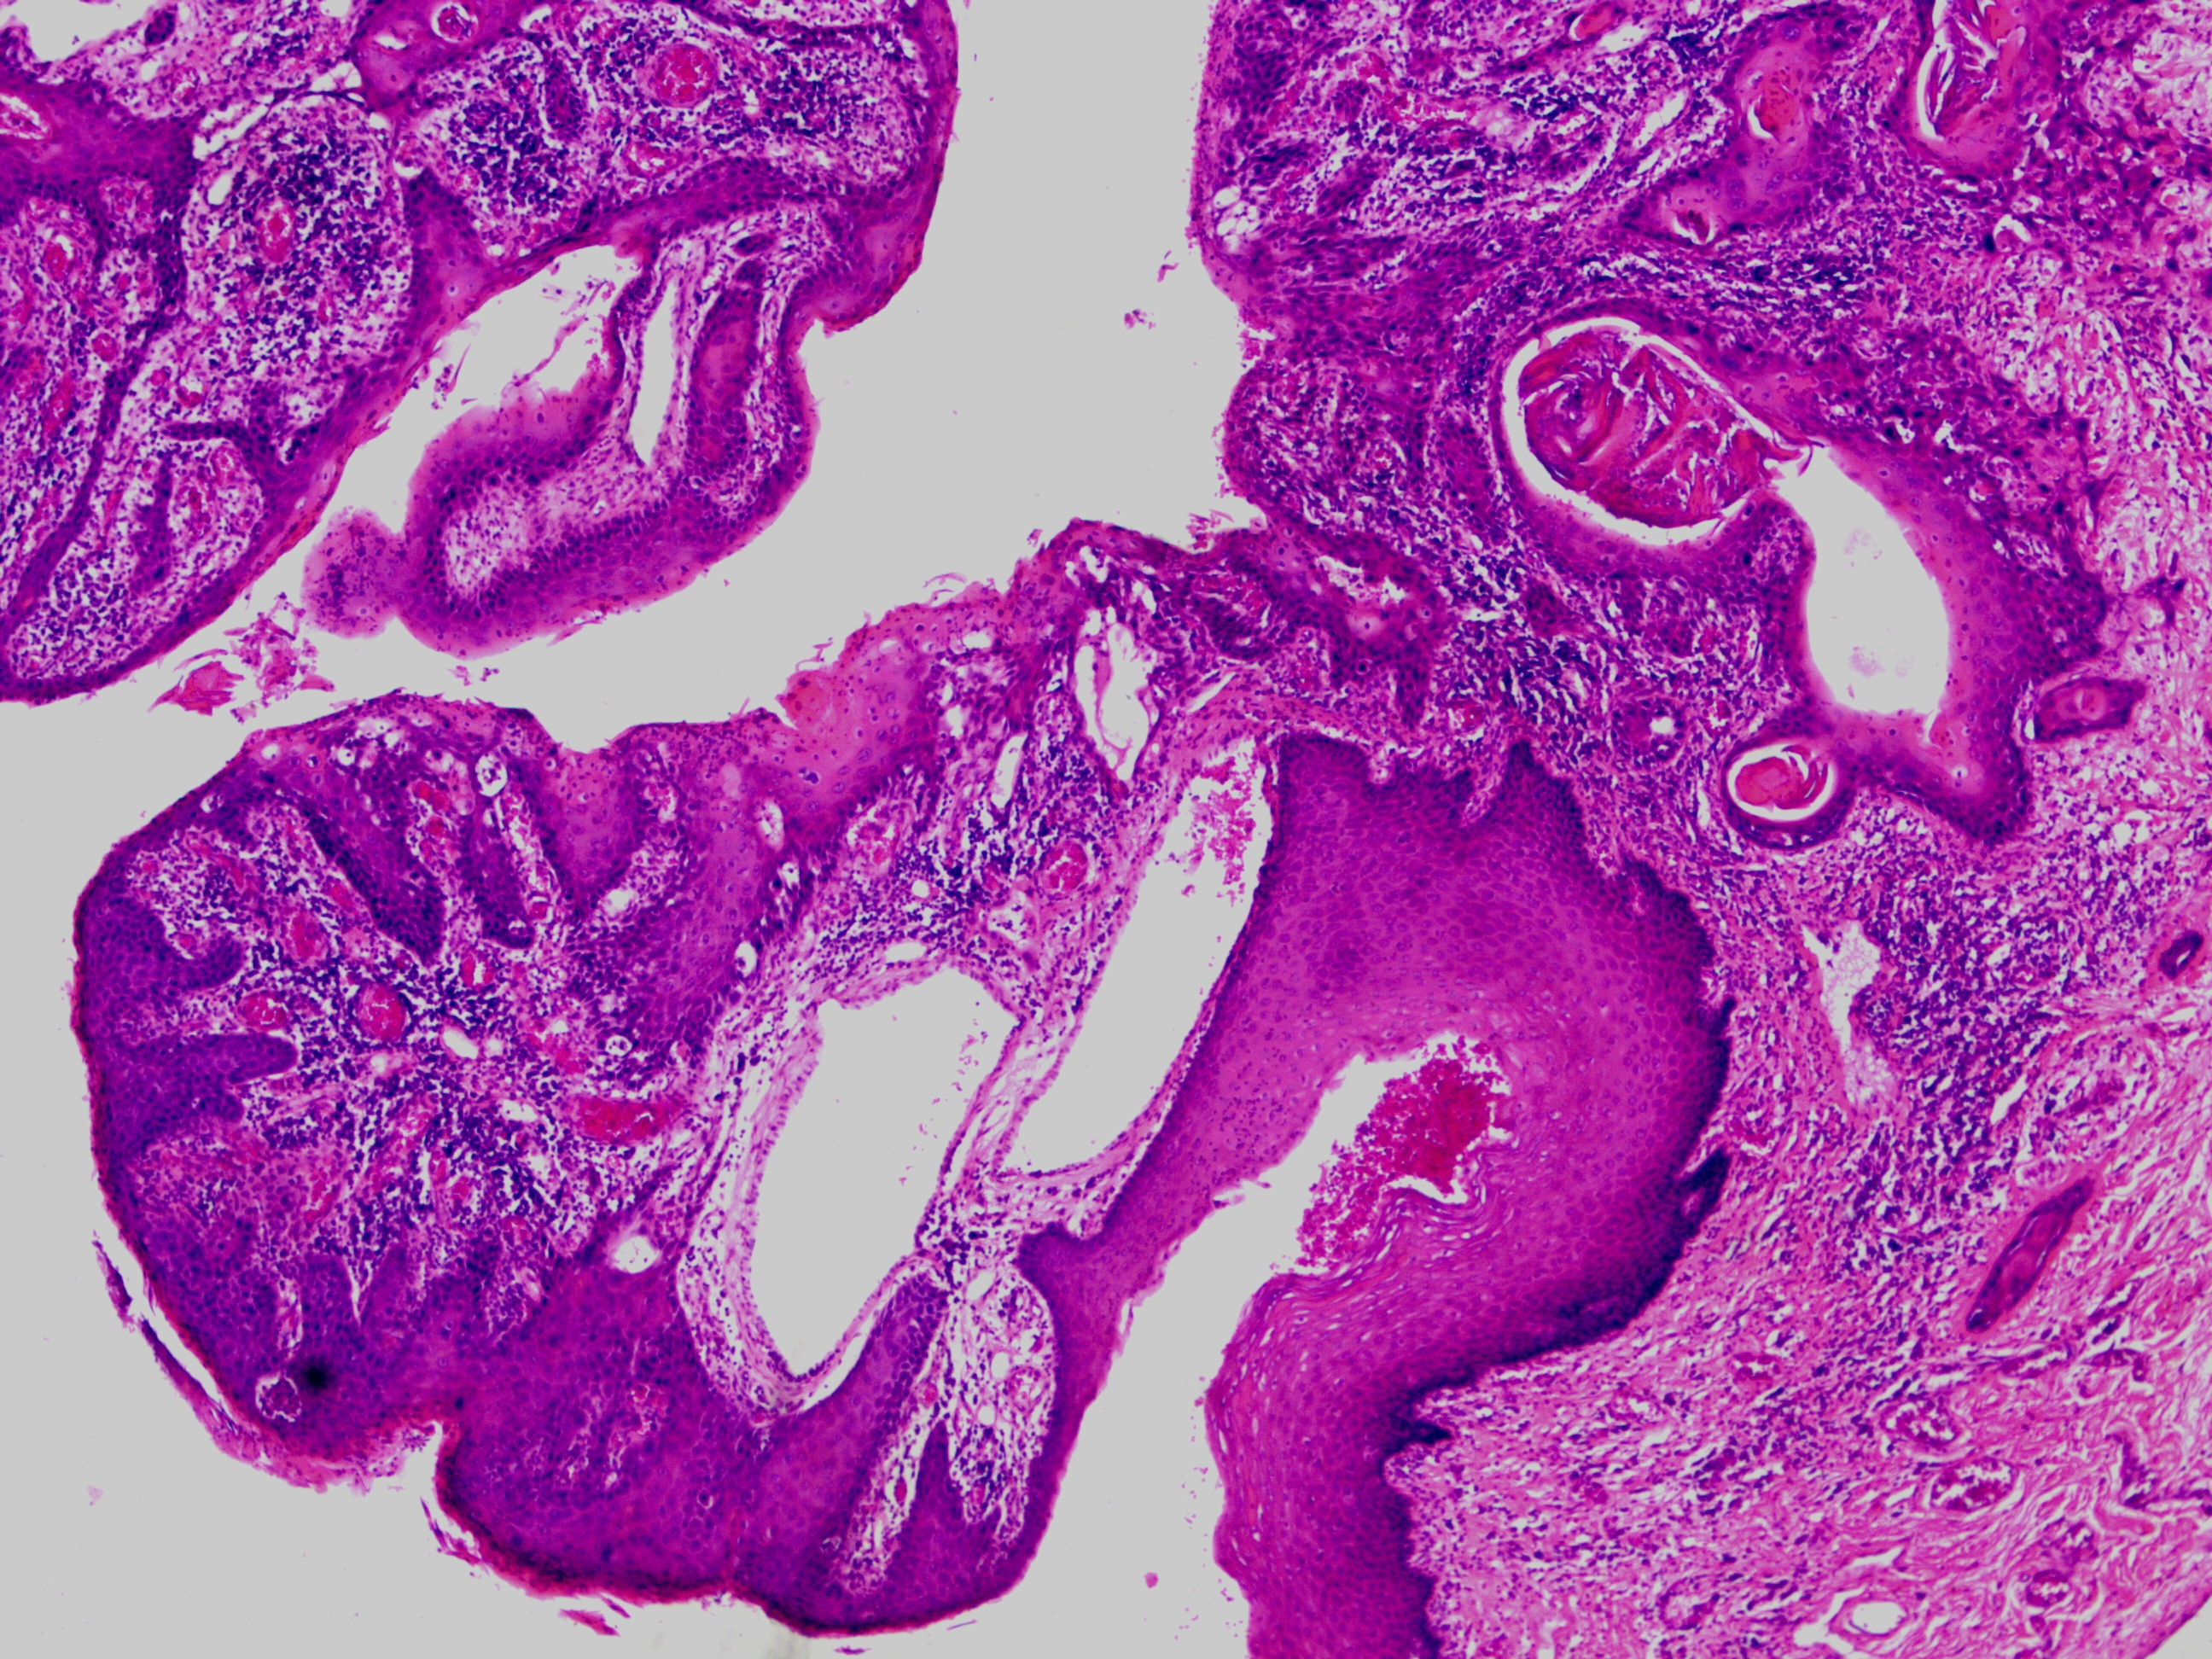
(H&E, 4× objective)
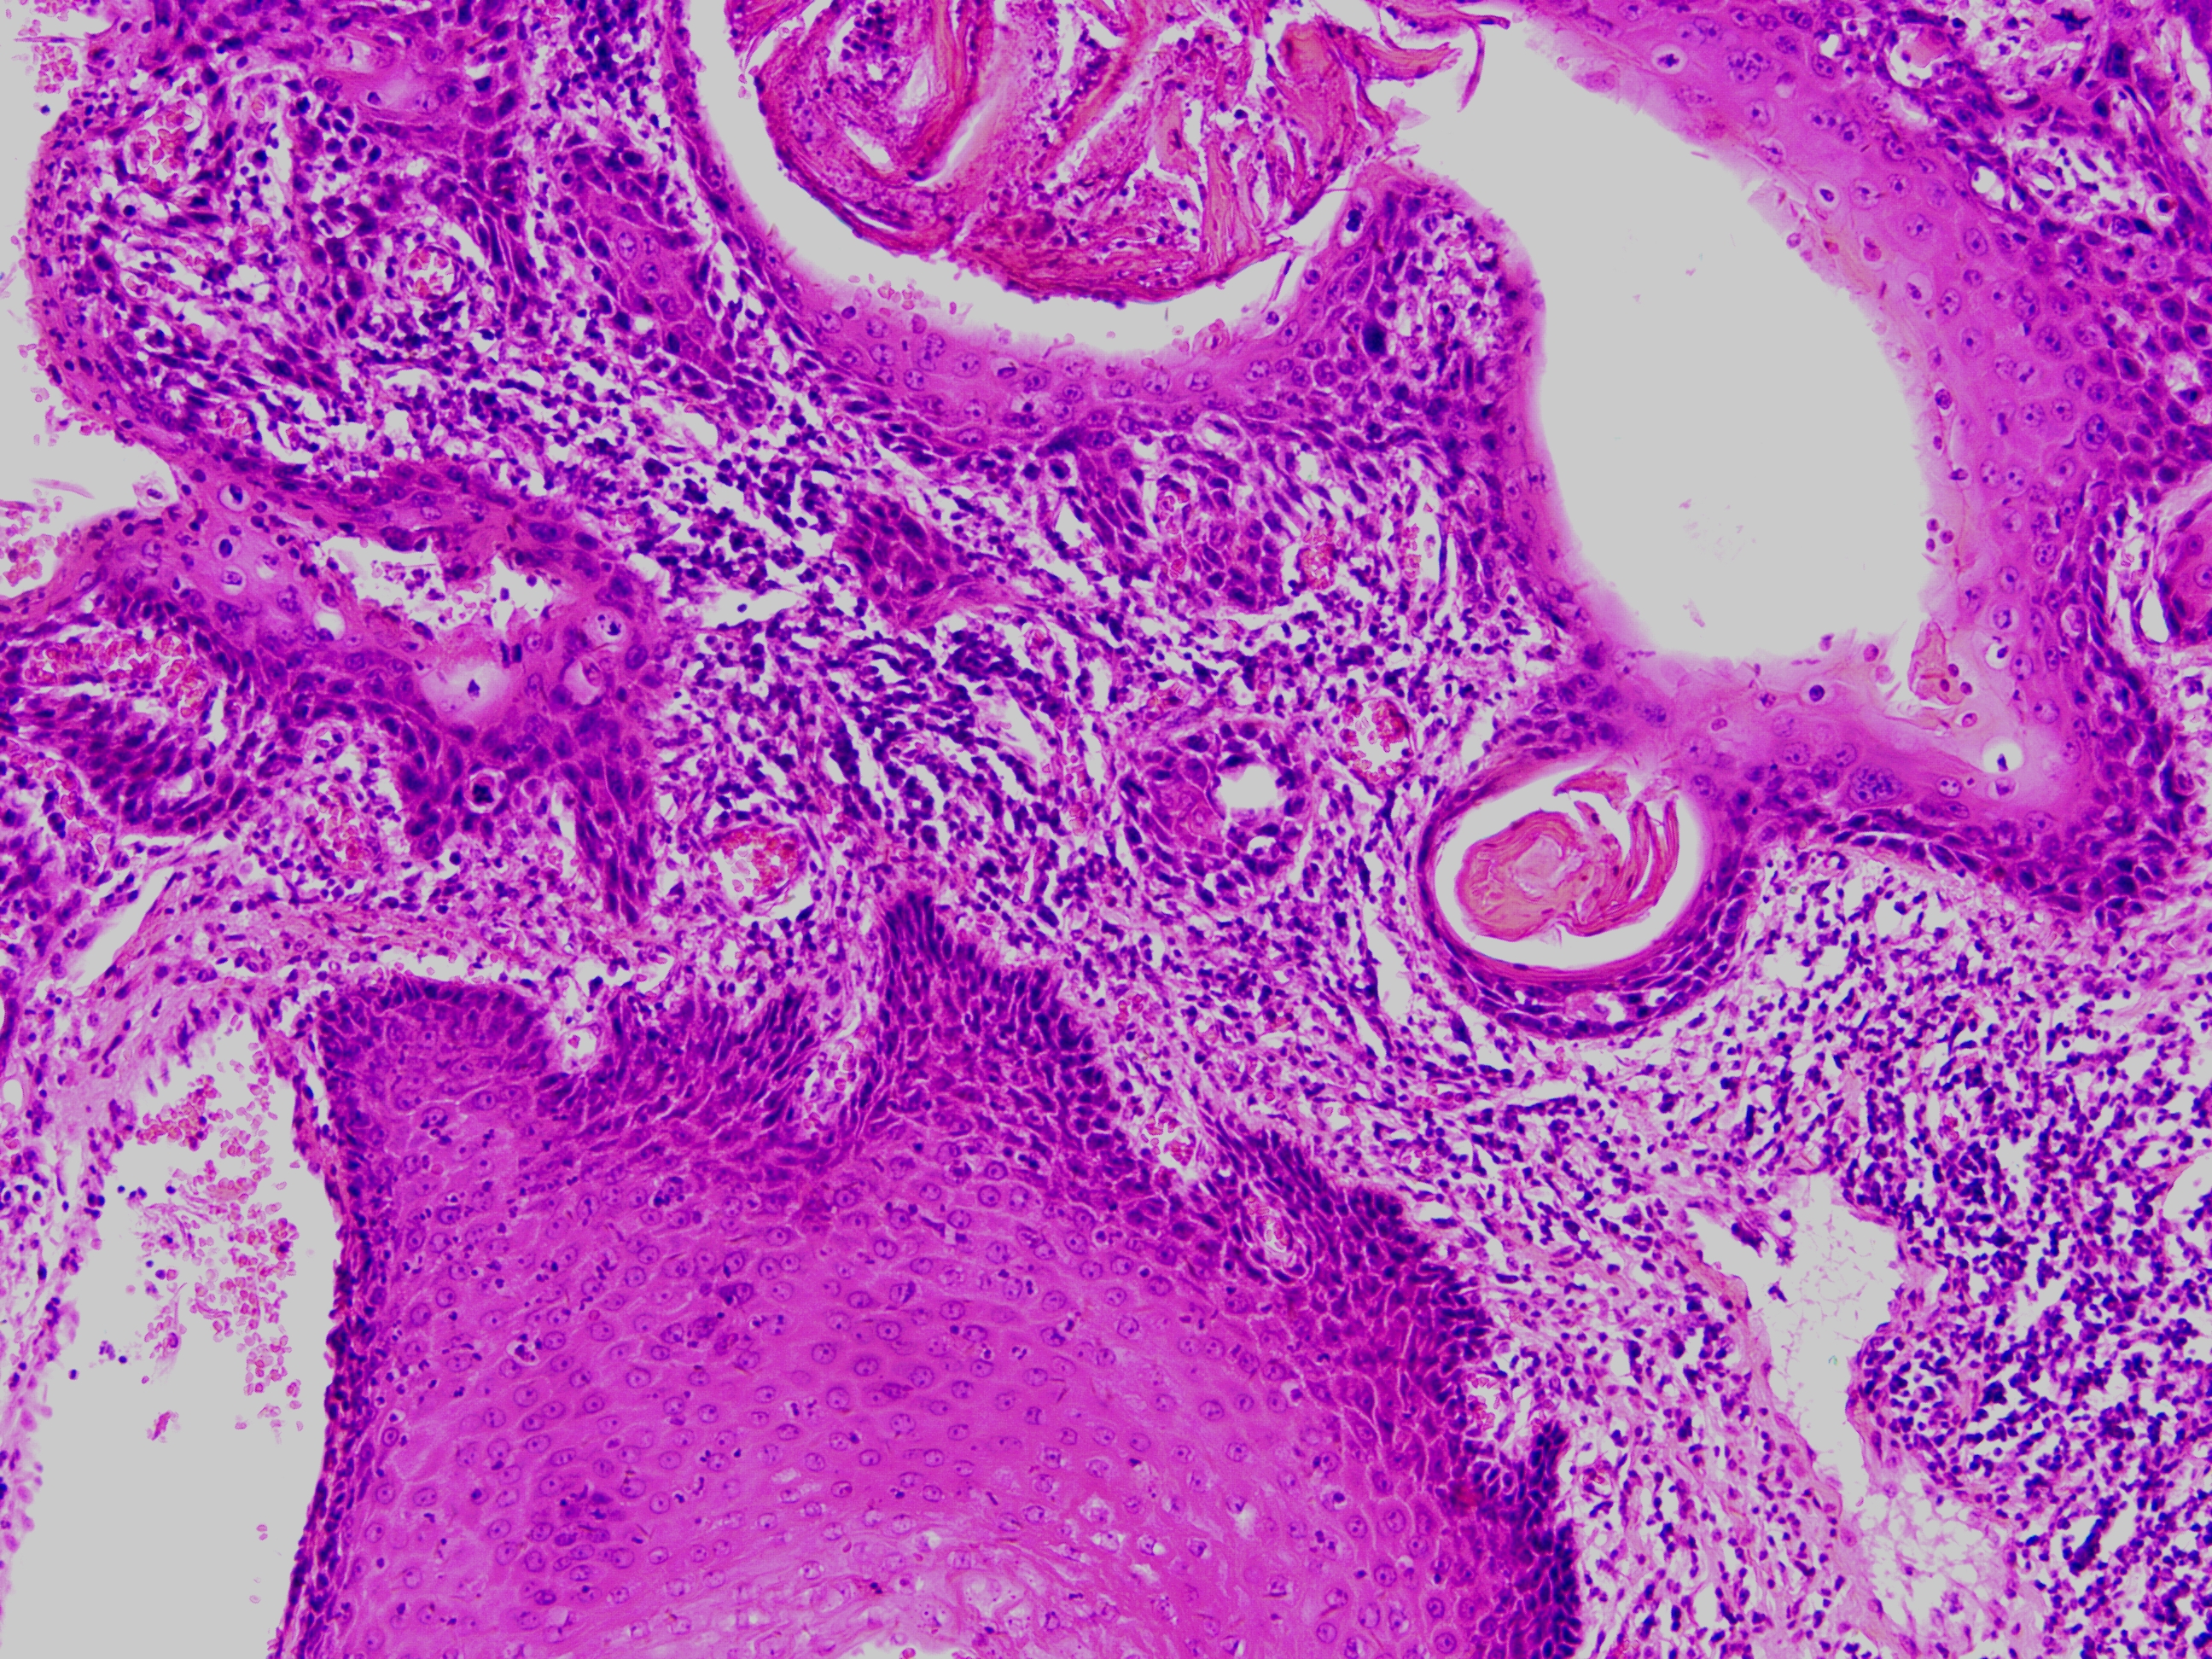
(H&E, 10× objective)
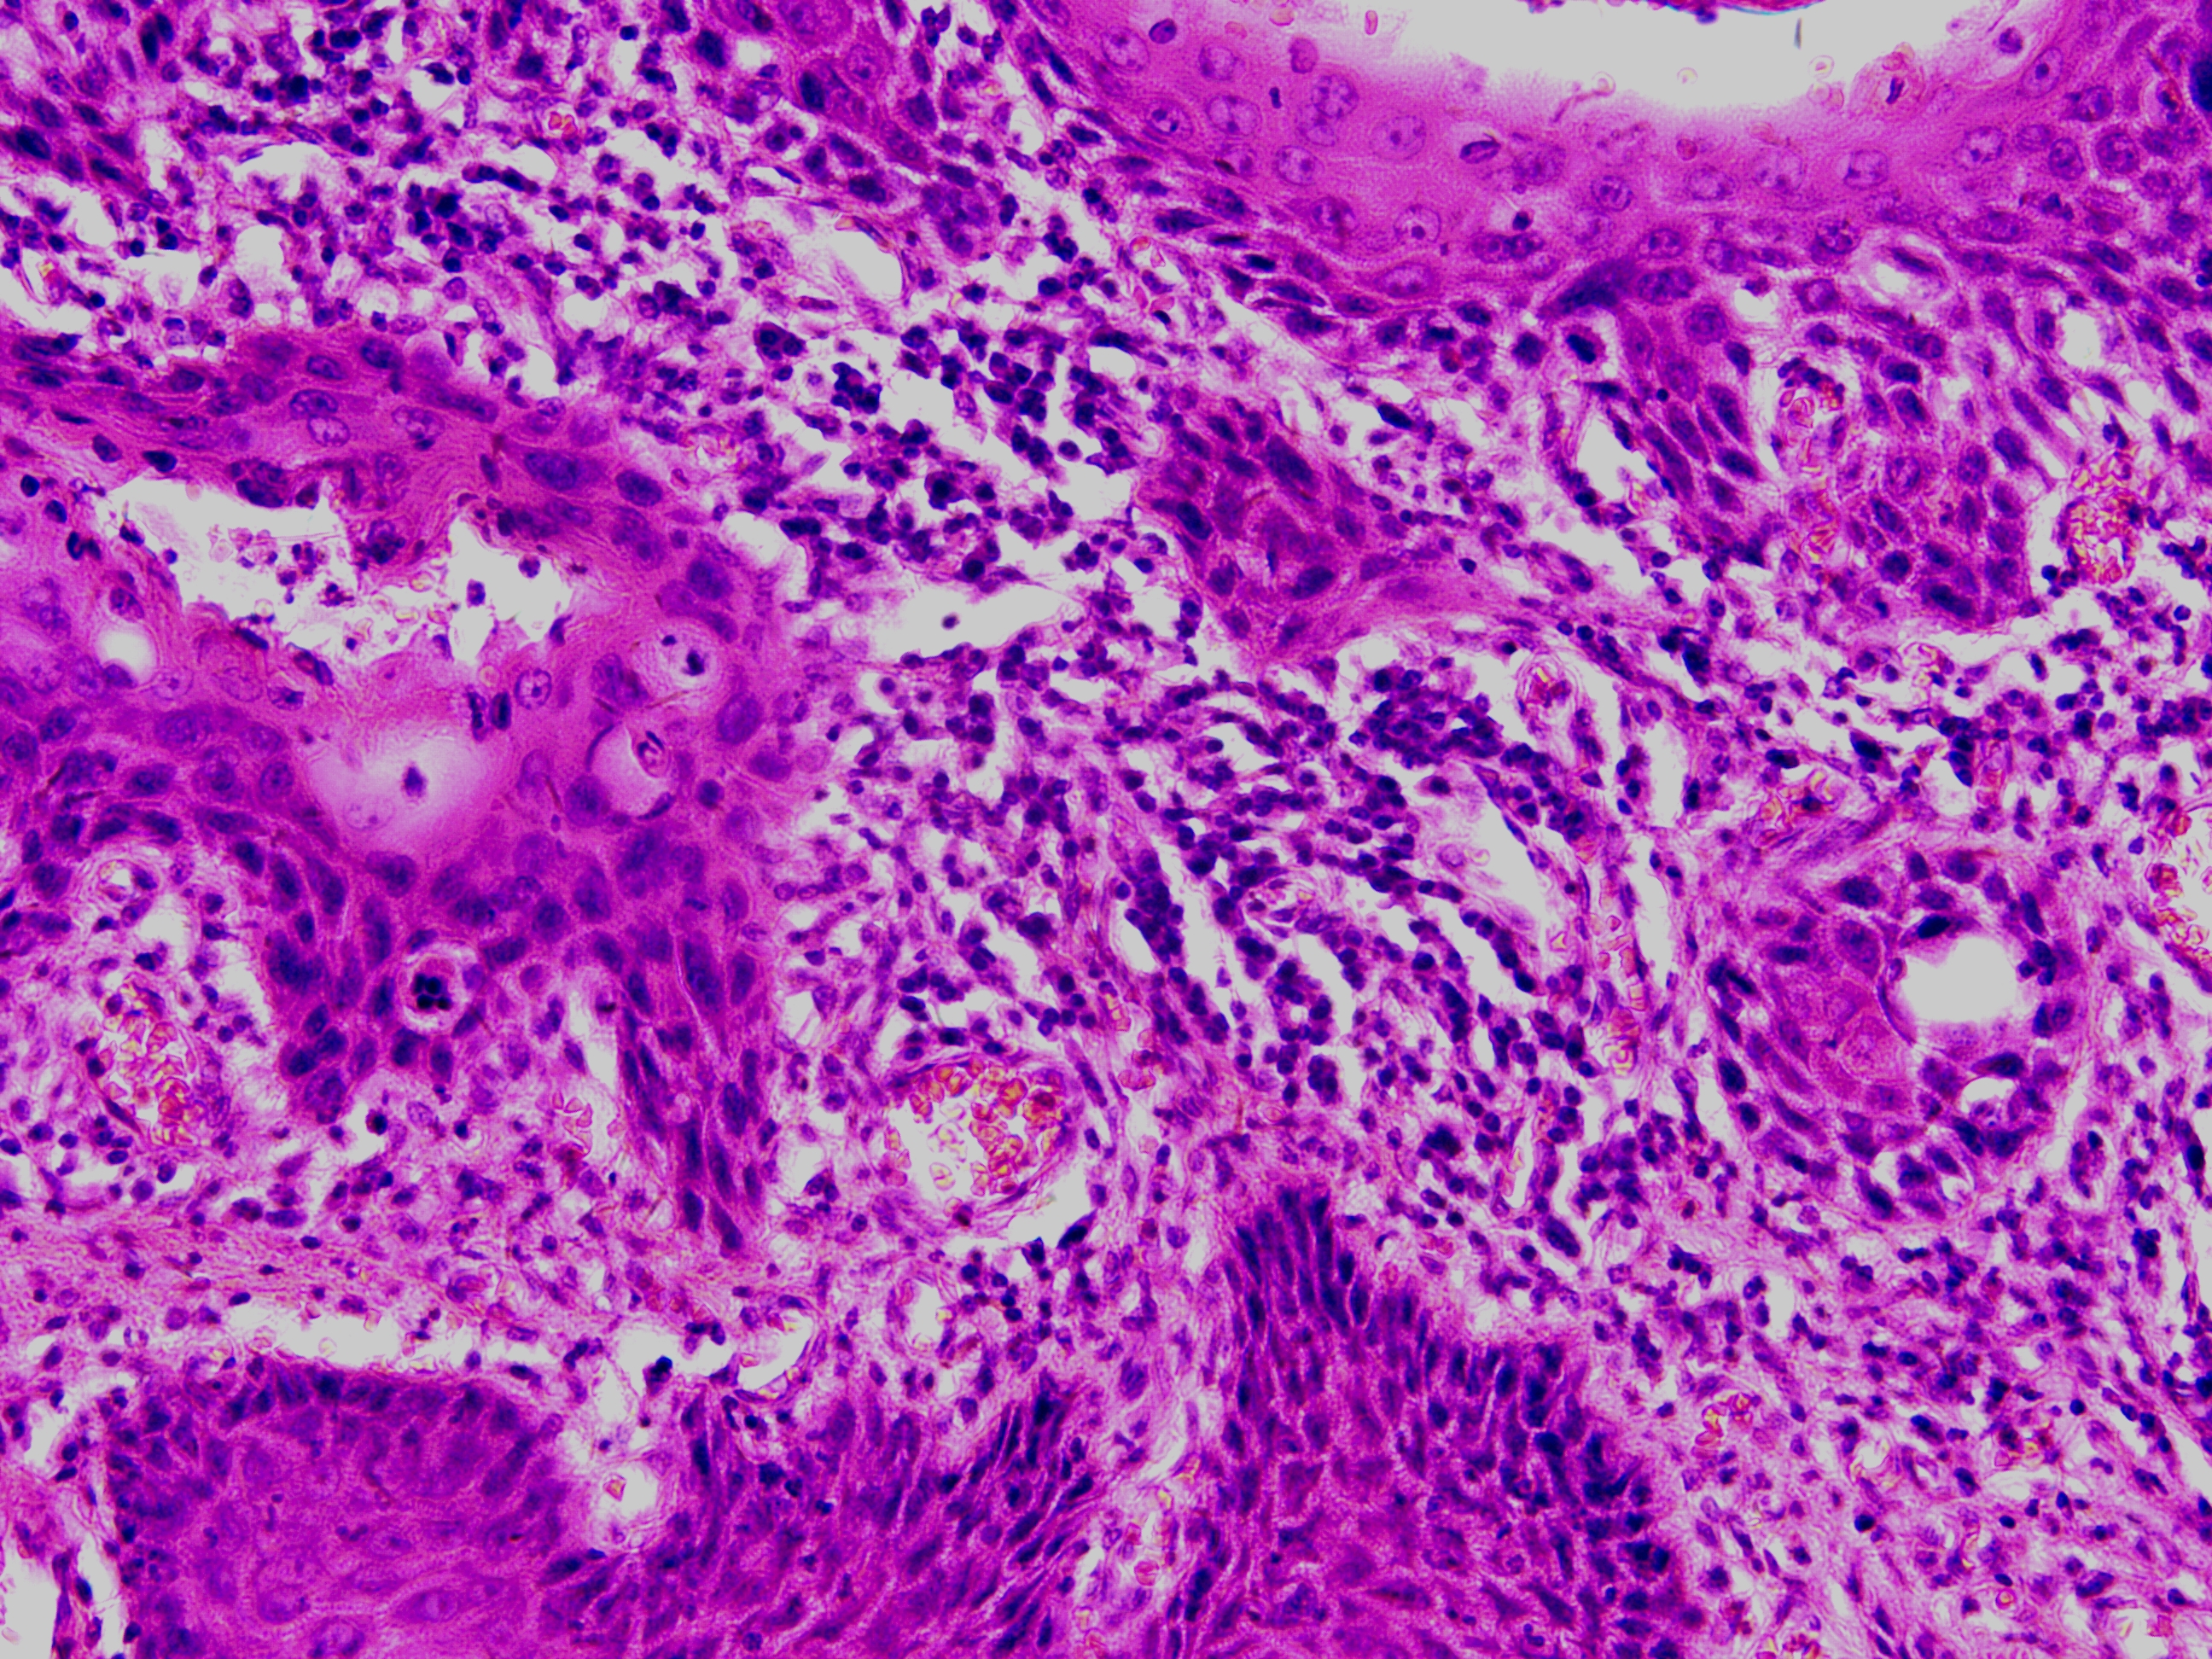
(H&E, 20× objective)
Formalin-fixed, paraffin-embedded tissue from the gingiva or jaw, stained with H&E; three microscope photos from the tumor.
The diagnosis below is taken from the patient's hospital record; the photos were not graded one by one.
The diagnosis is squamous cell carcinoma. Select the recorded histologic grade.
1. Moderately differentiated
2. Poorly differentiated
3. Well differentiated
Well differentiated (option 3).